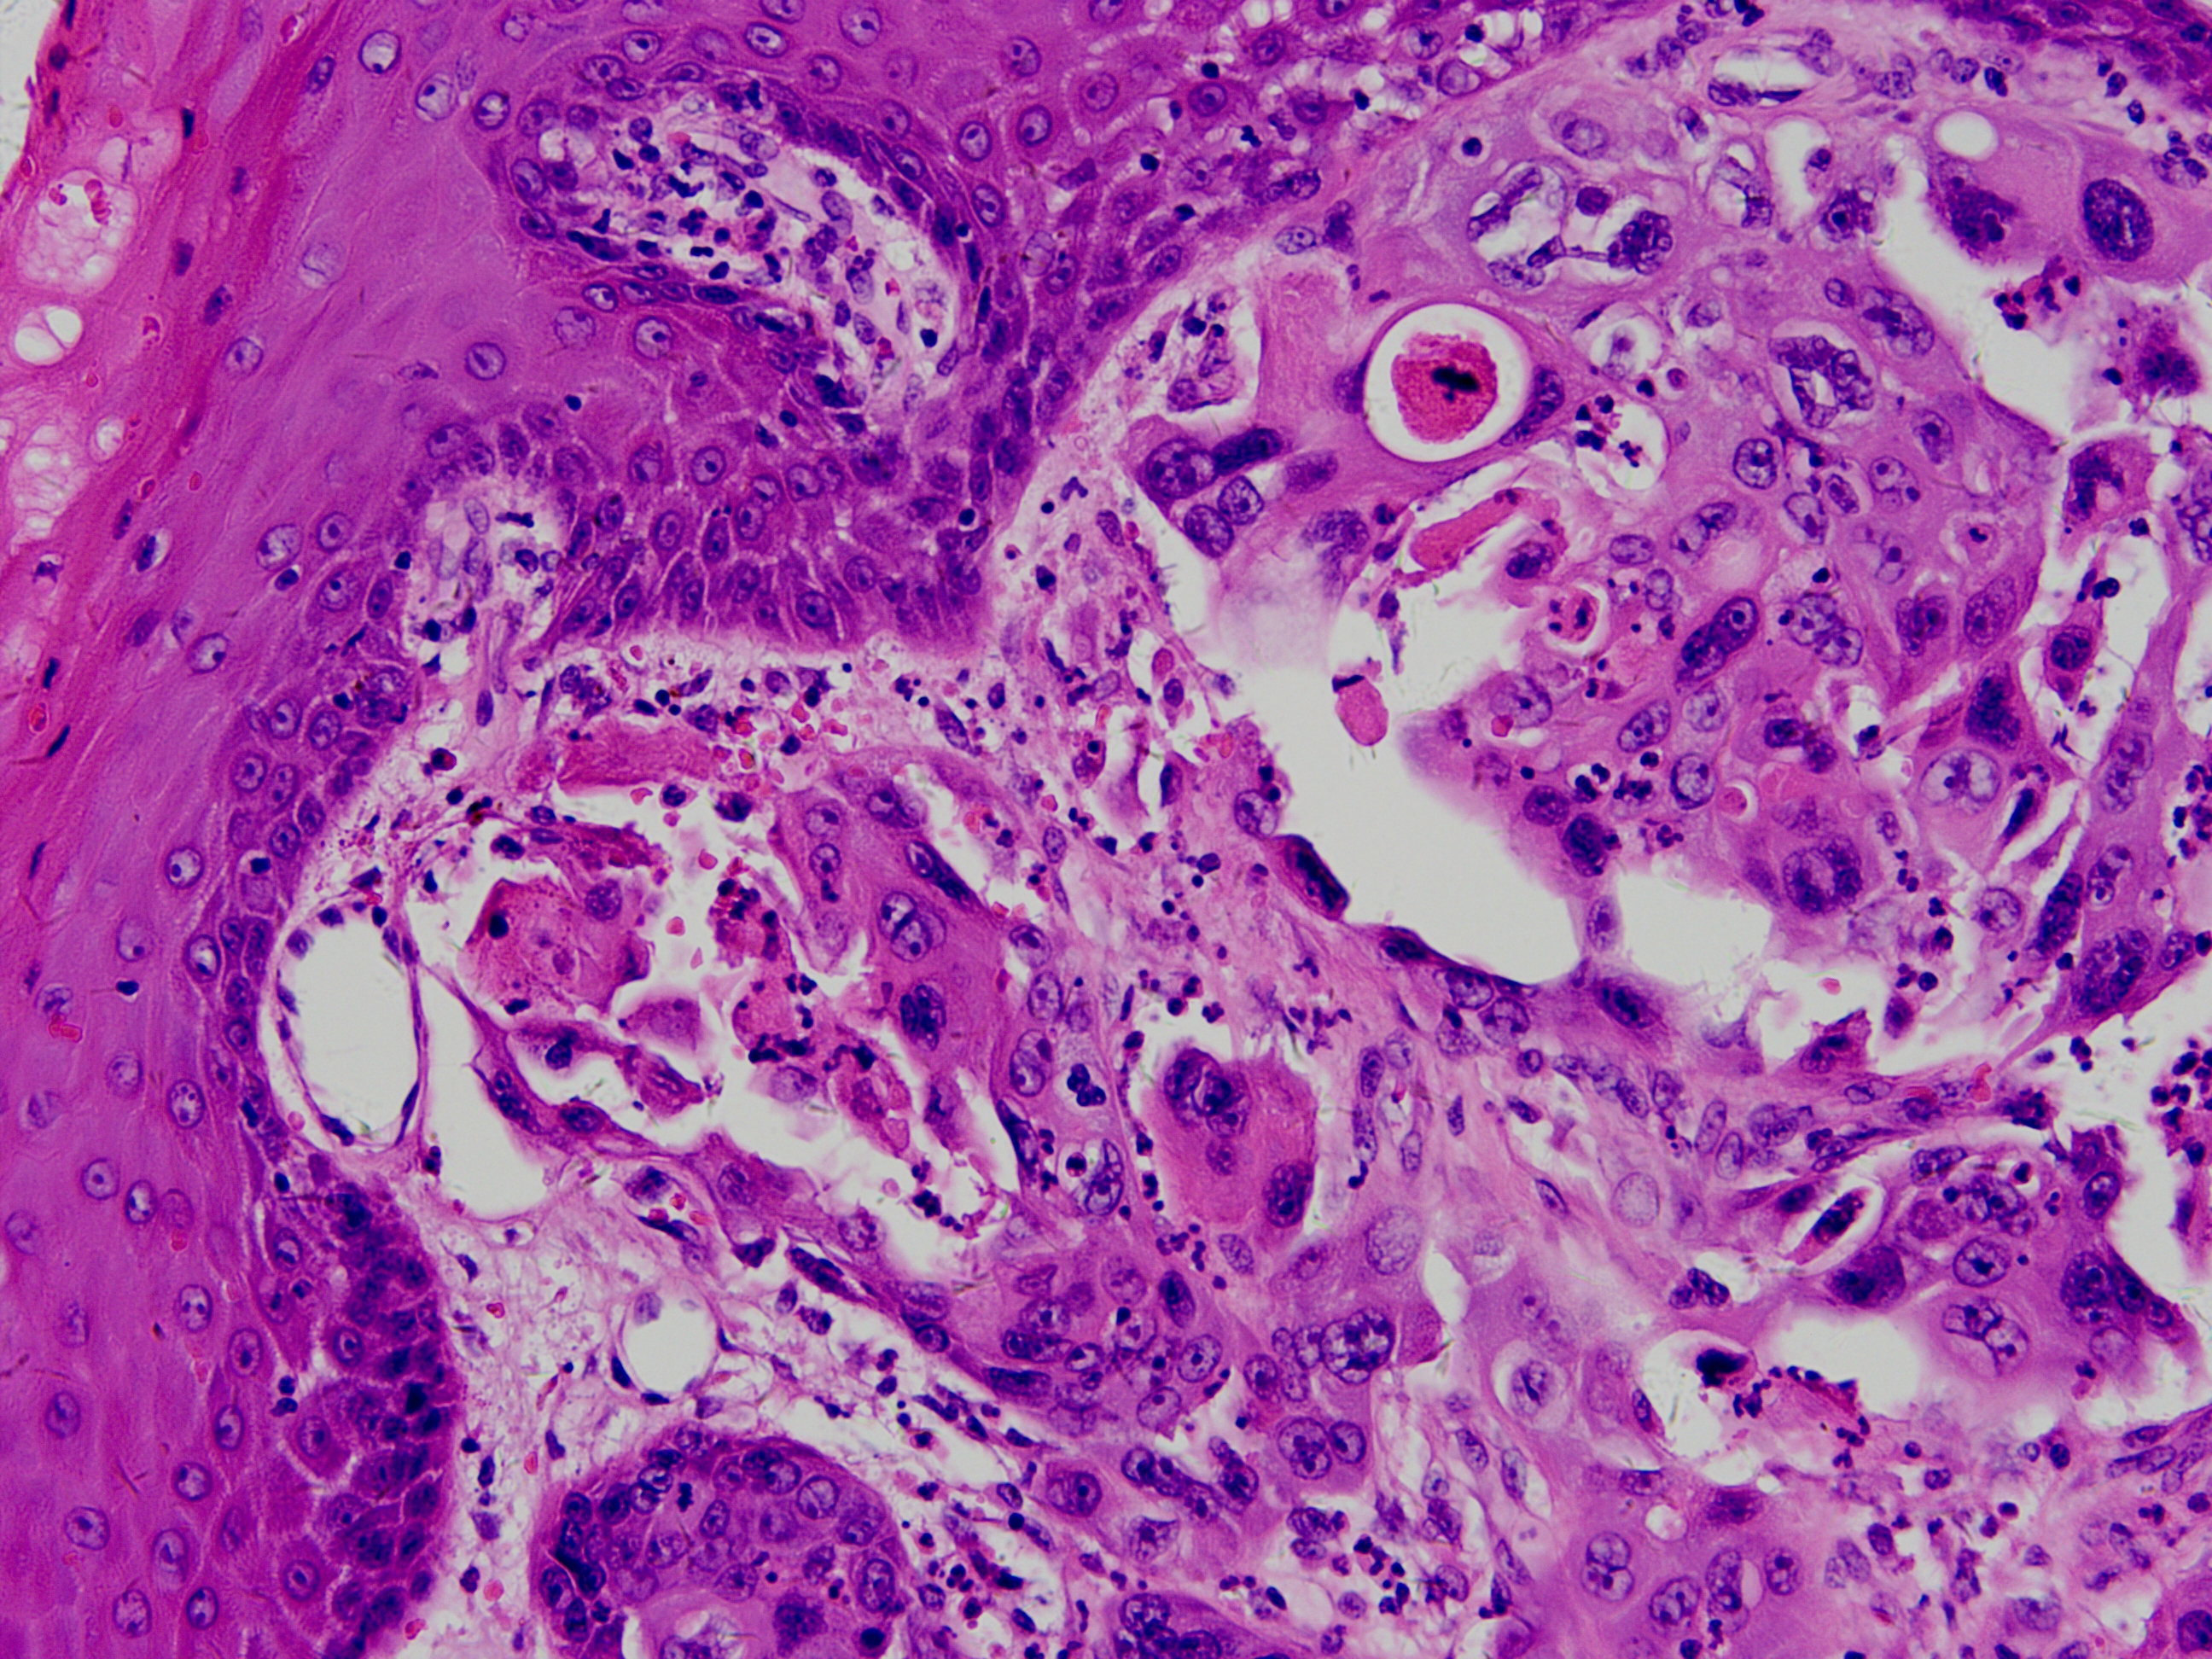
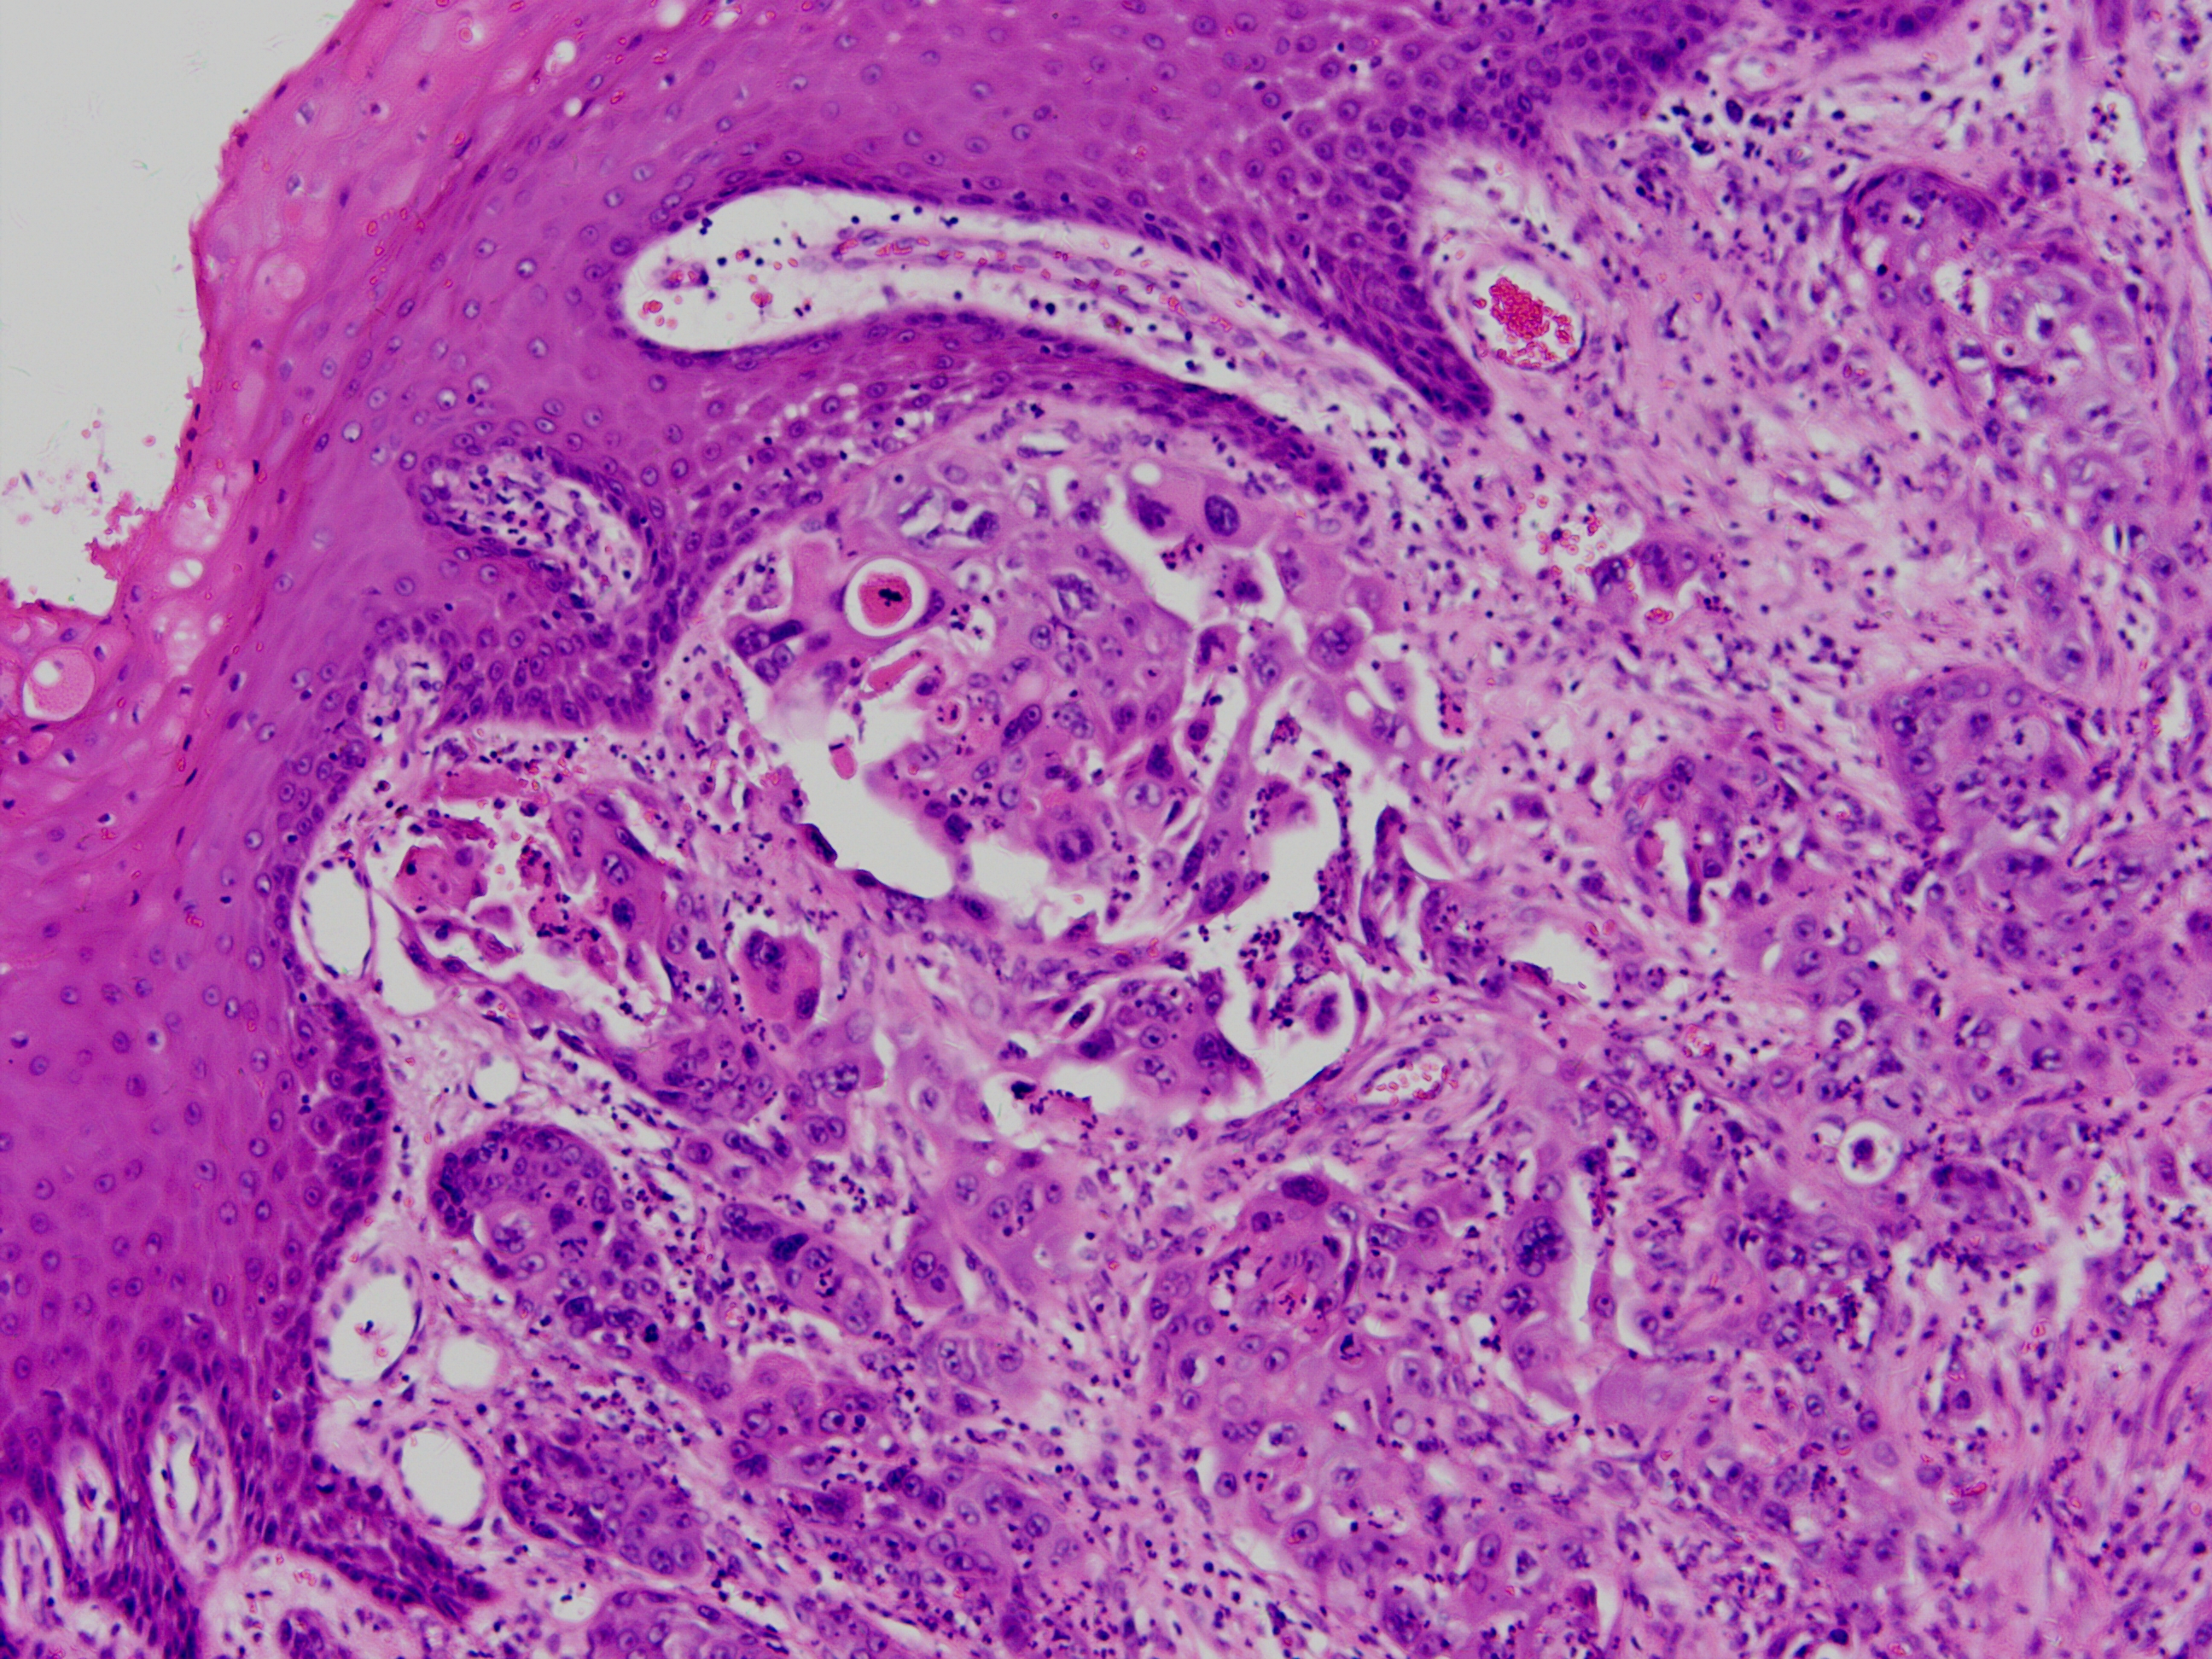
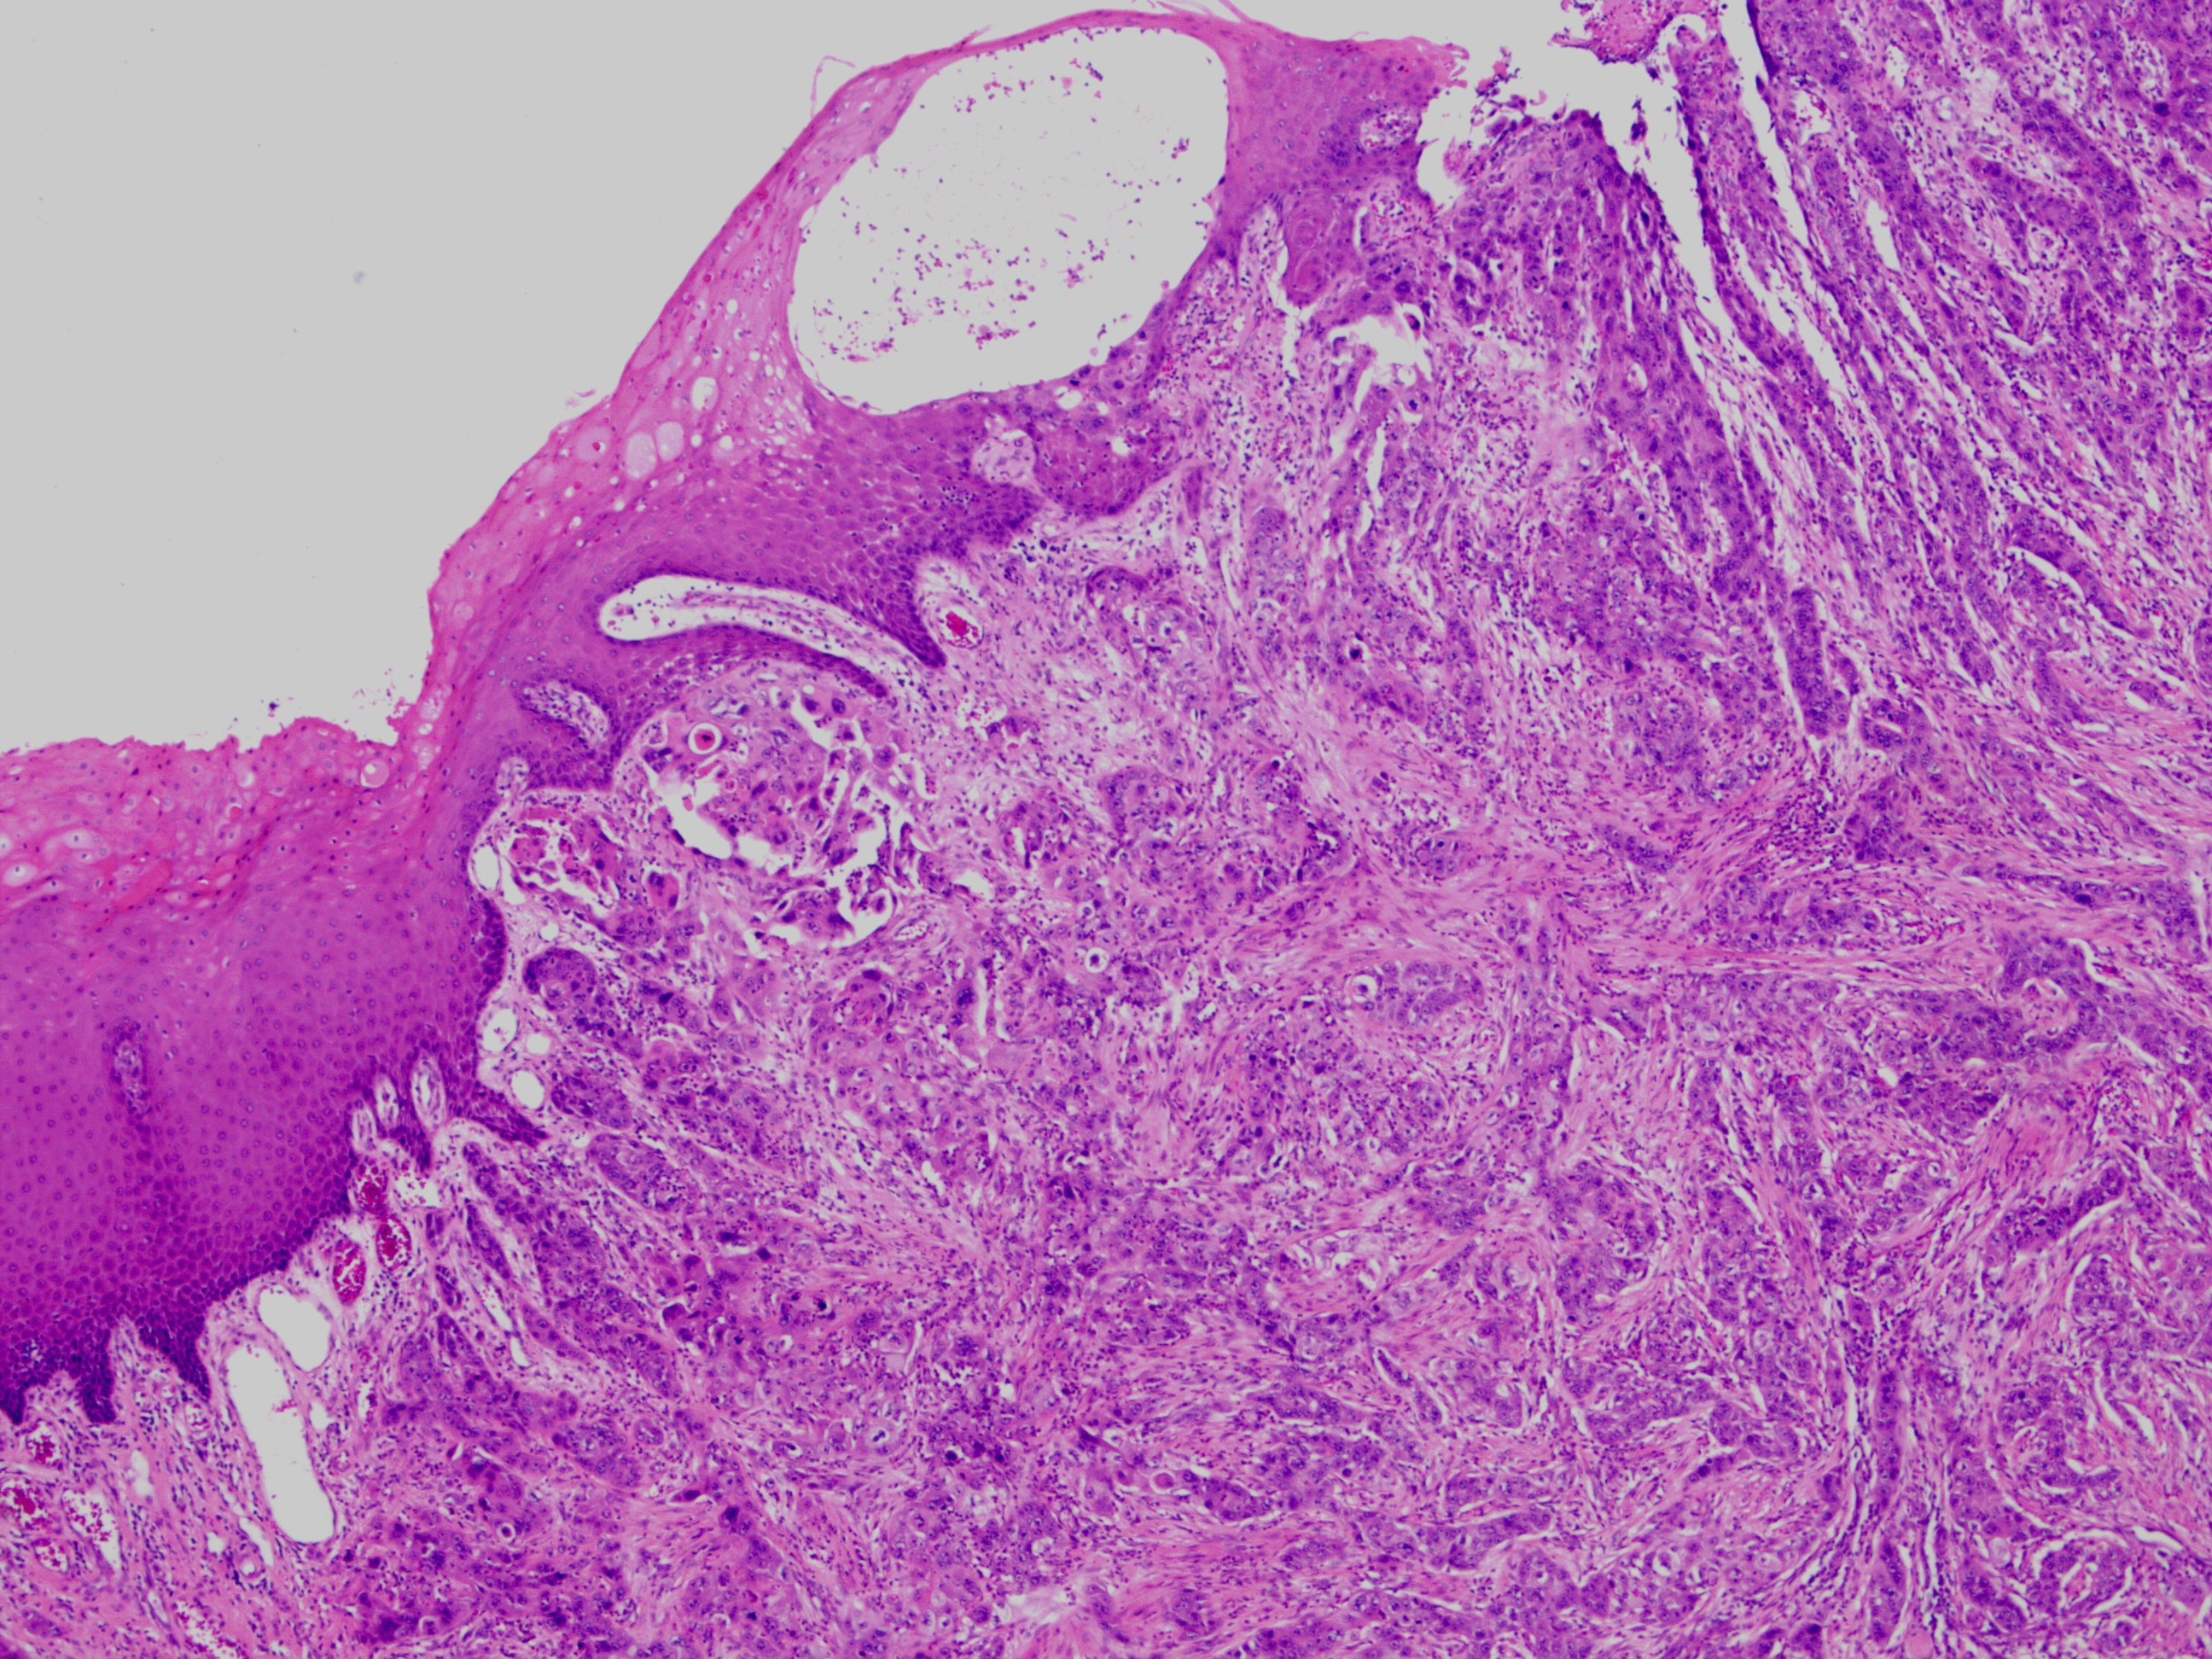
Formalin-fixed, paraffin-embedded tissue from the gingiva or jaw, stained with H&E; three views of one area from the lesion at total magnifications of 200×, 100× and 40×, in that order.
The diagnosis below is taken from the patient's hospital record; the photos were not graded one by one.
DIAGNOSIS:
Squamous cell carcinoma (SCC), poorly differentiated.